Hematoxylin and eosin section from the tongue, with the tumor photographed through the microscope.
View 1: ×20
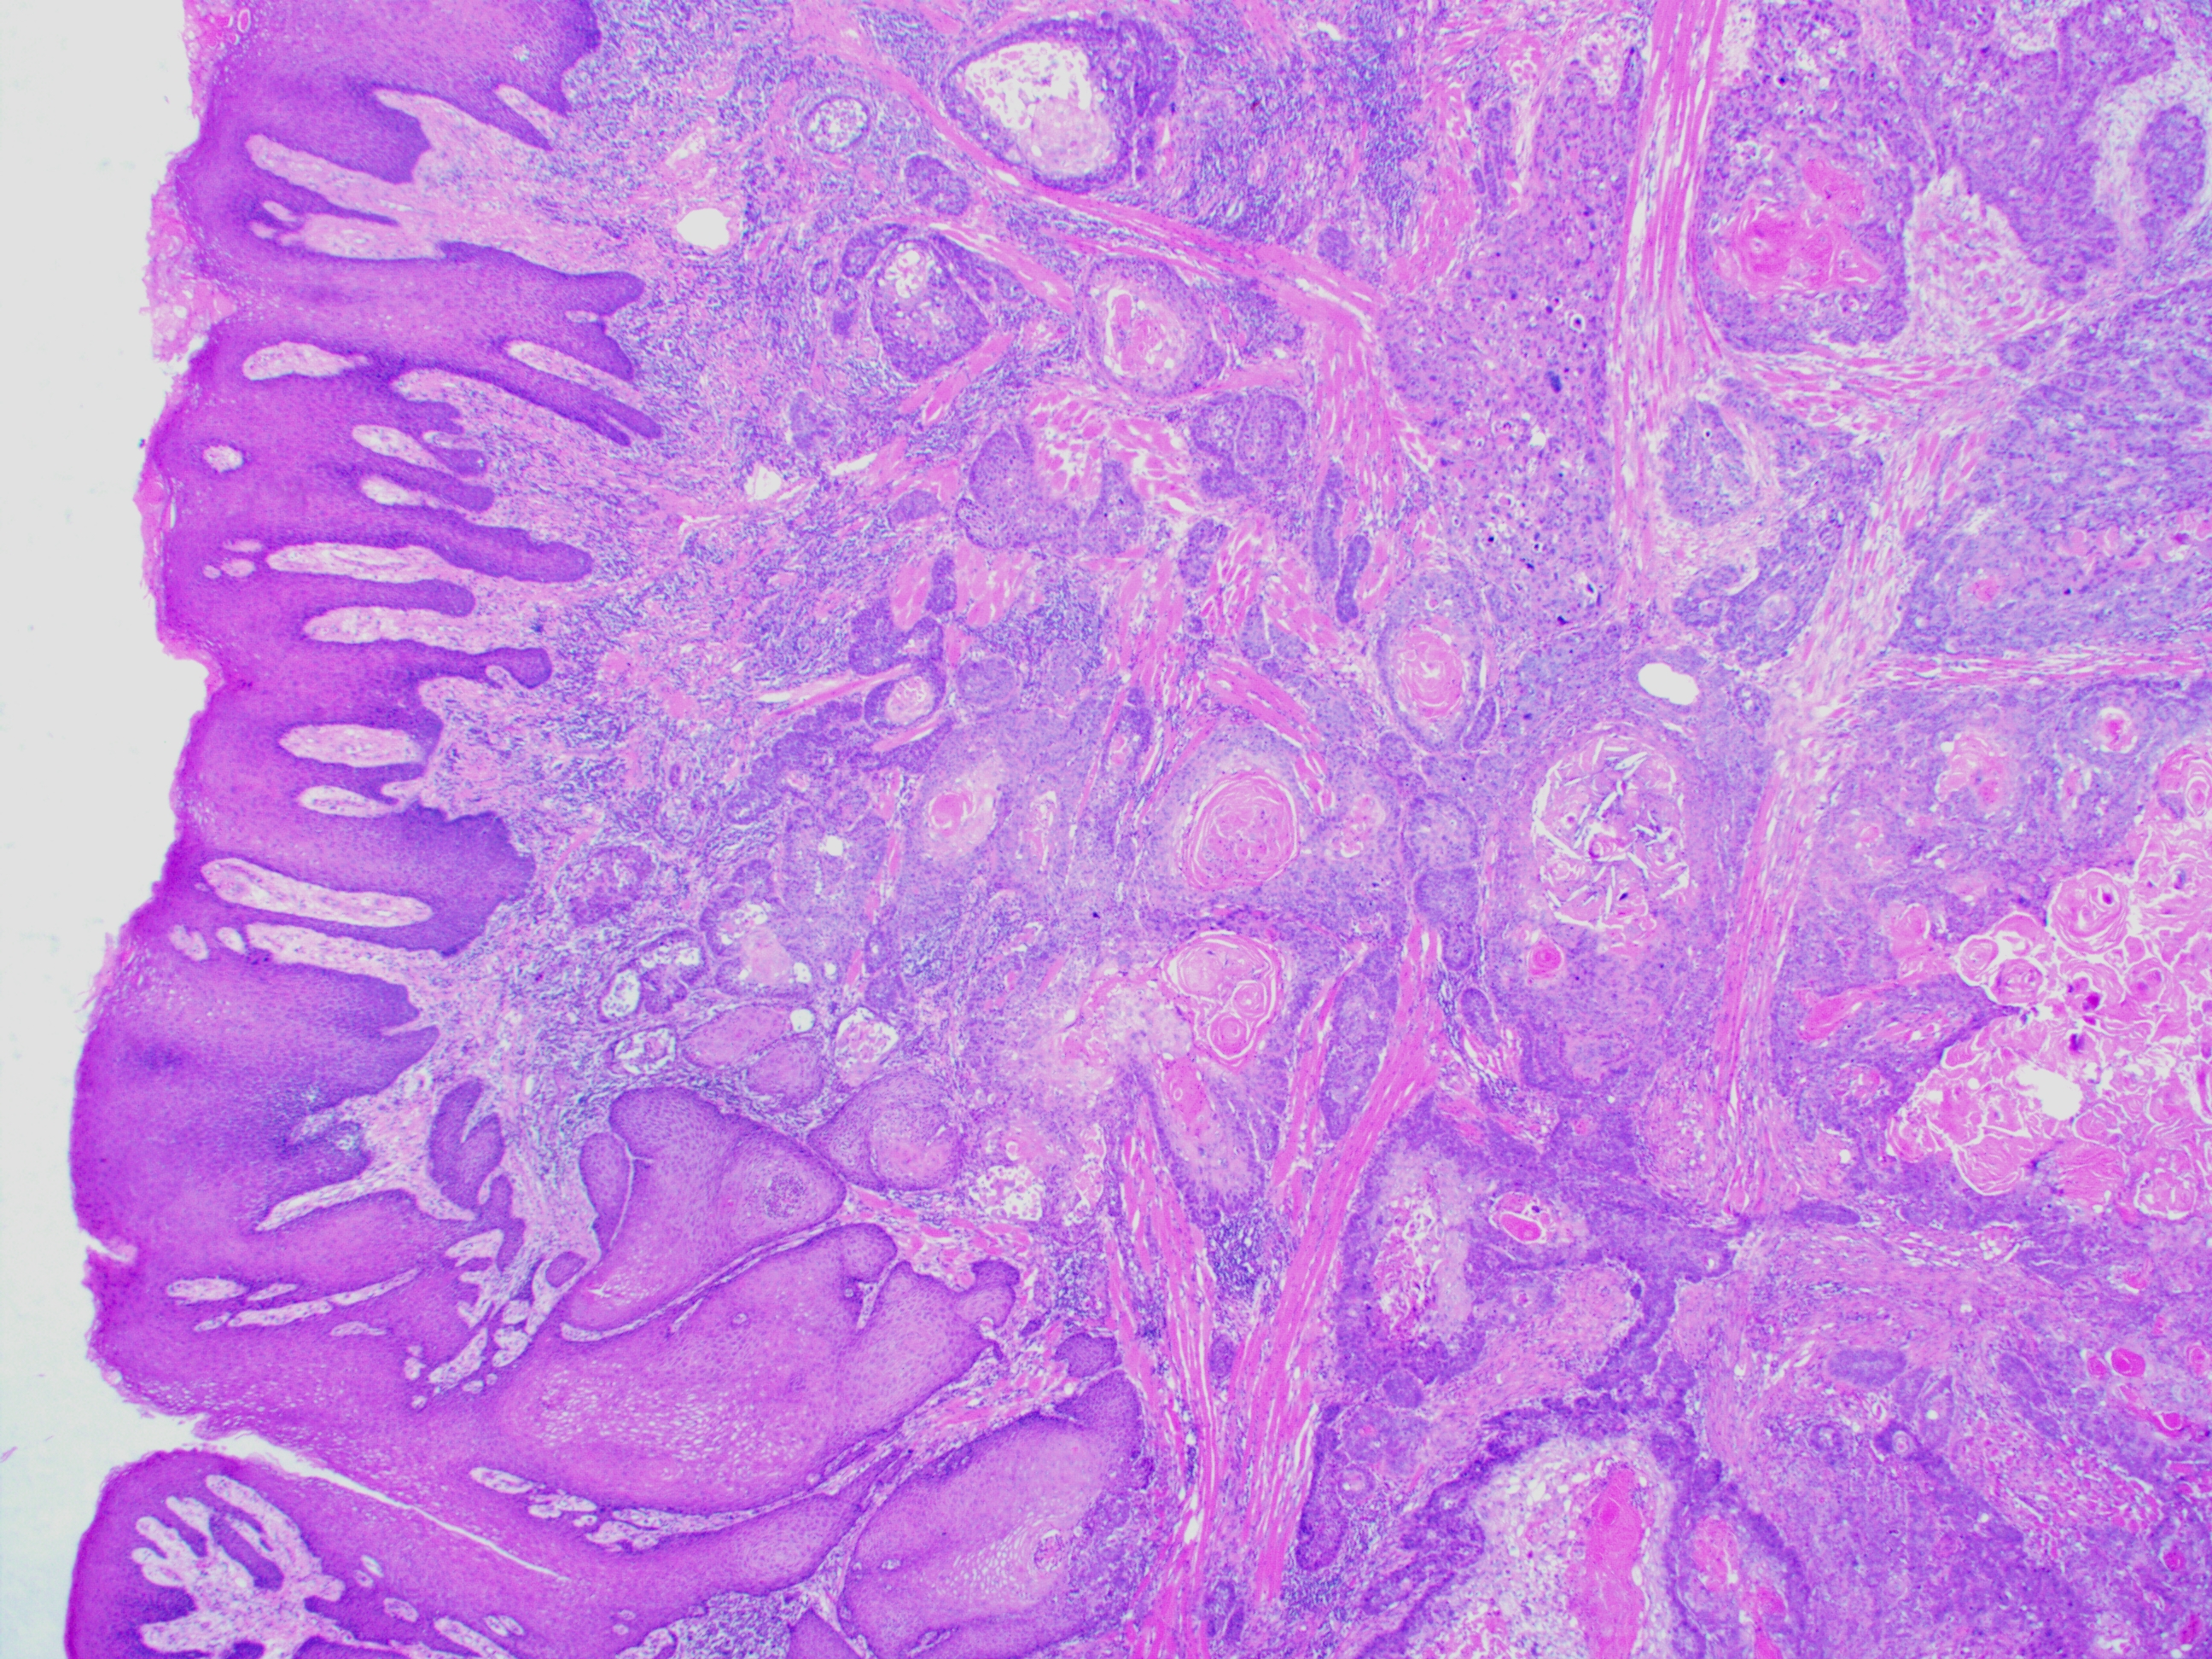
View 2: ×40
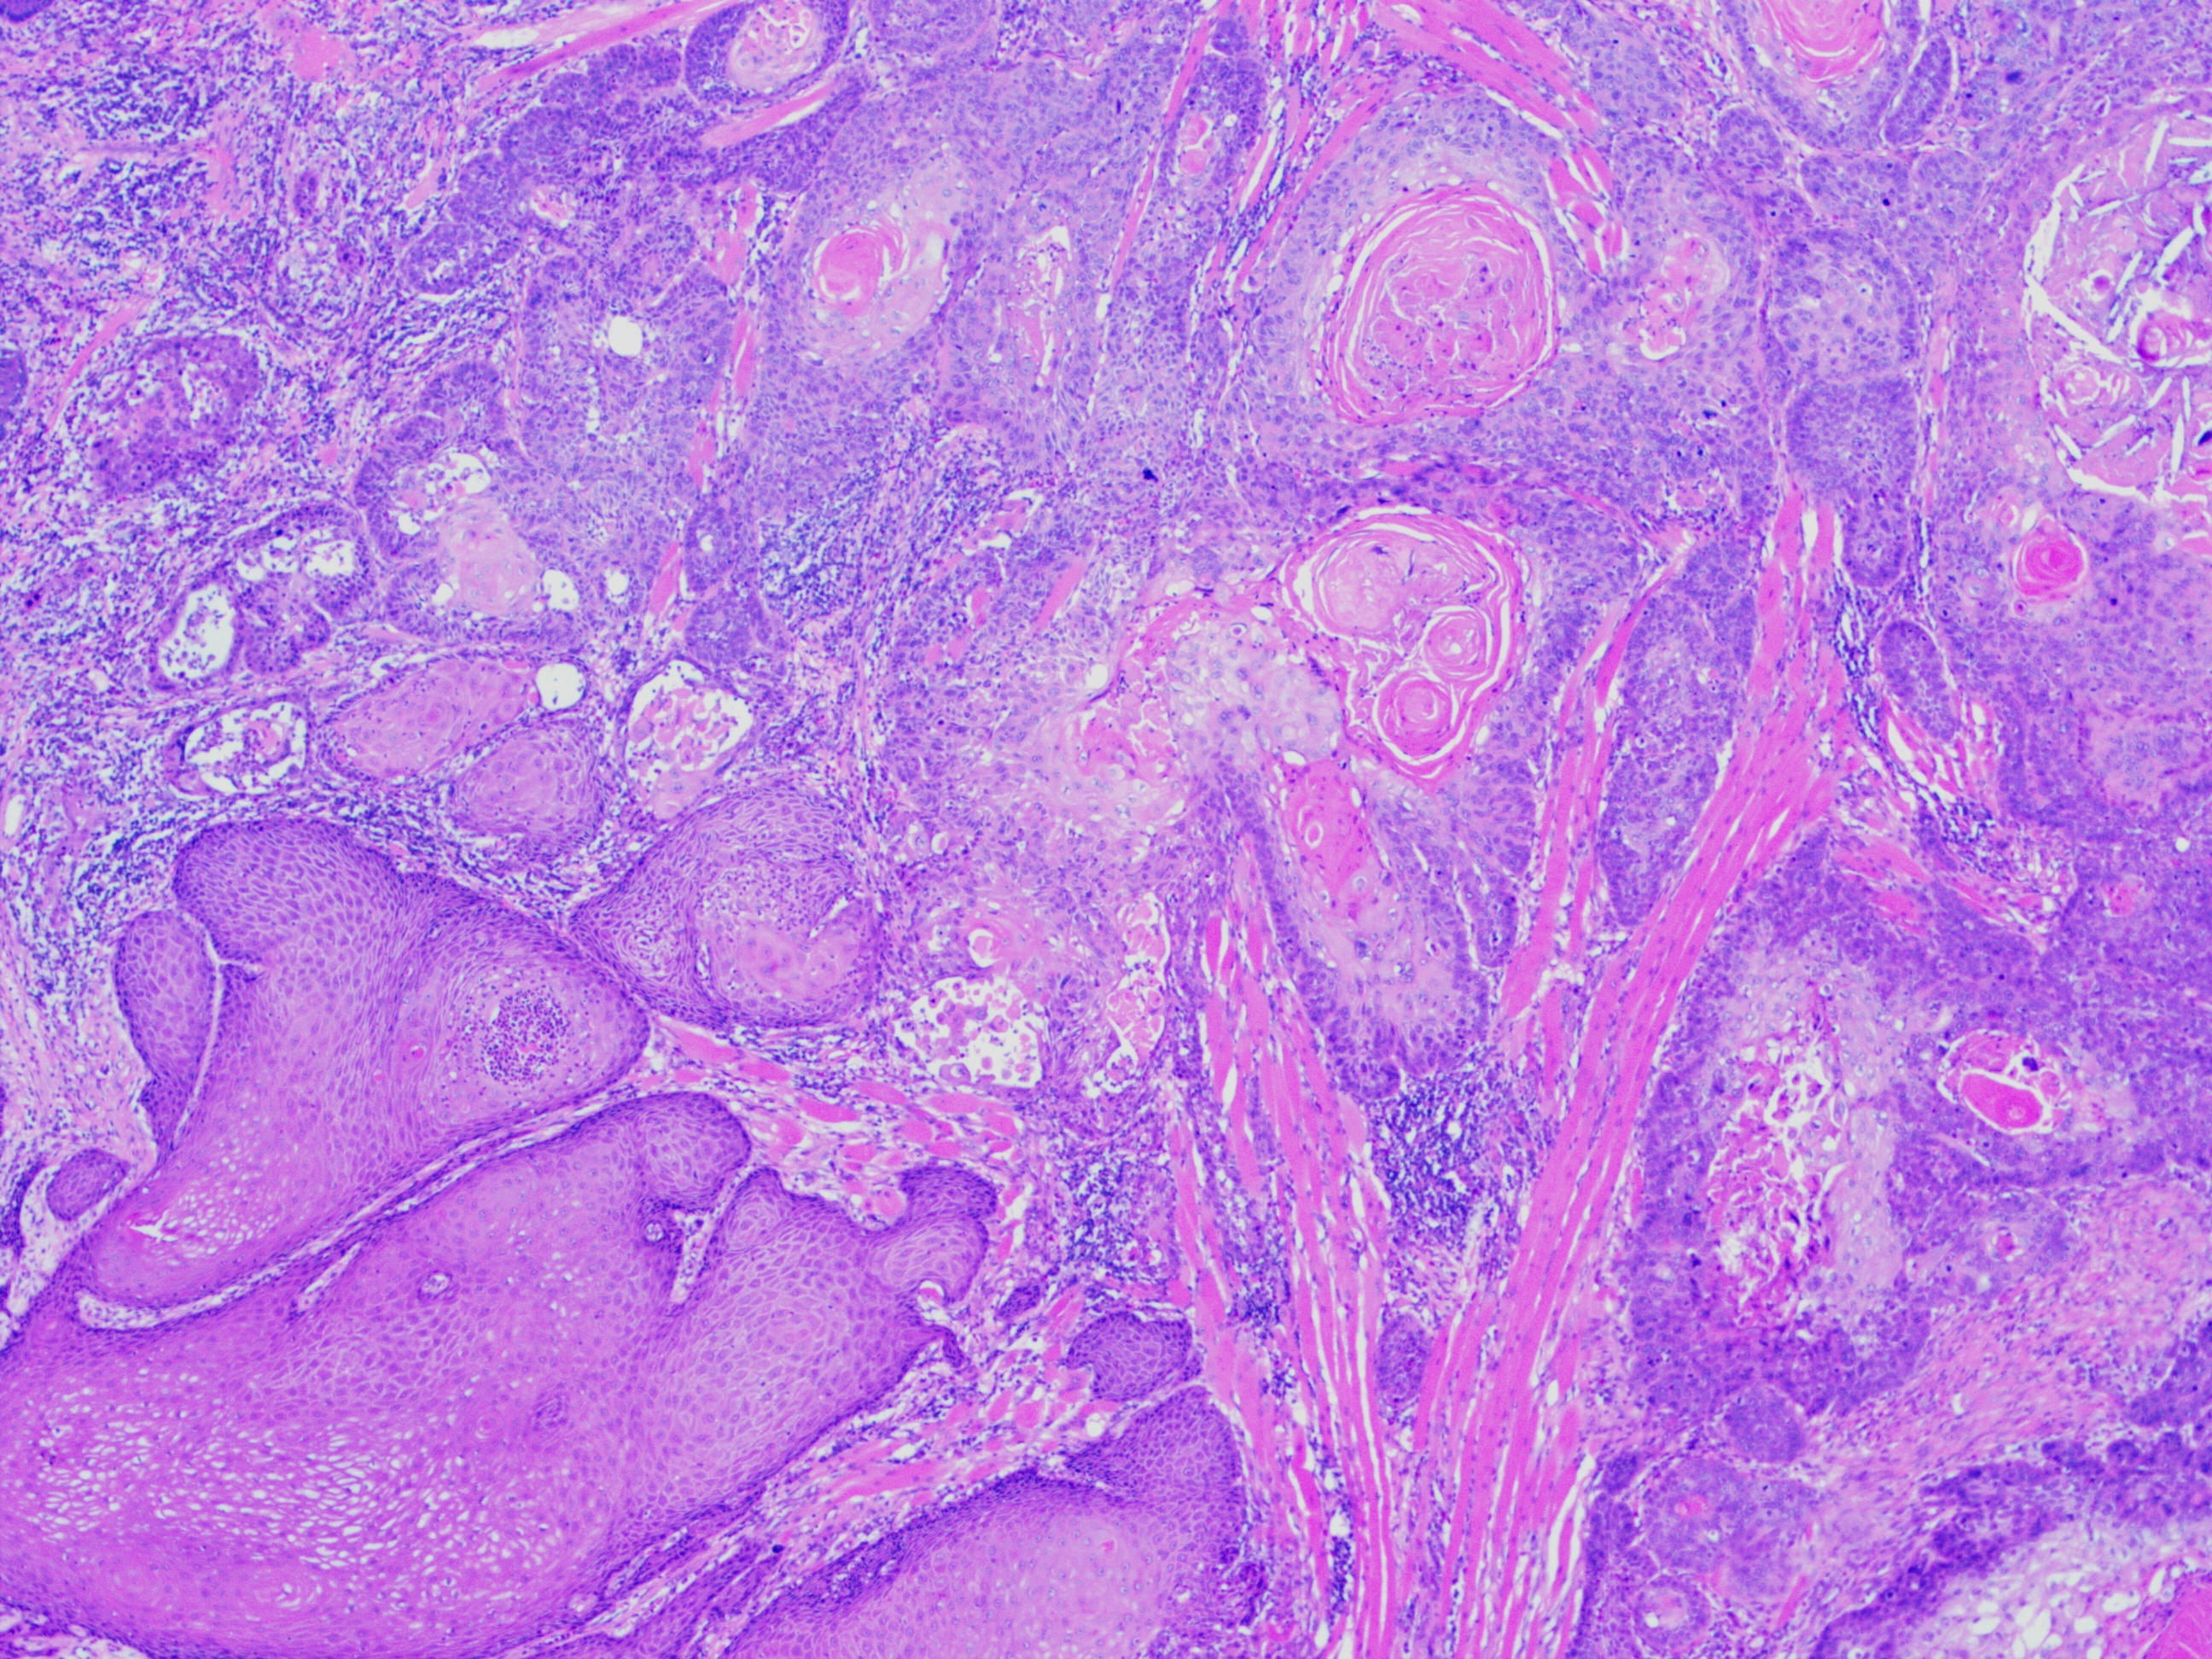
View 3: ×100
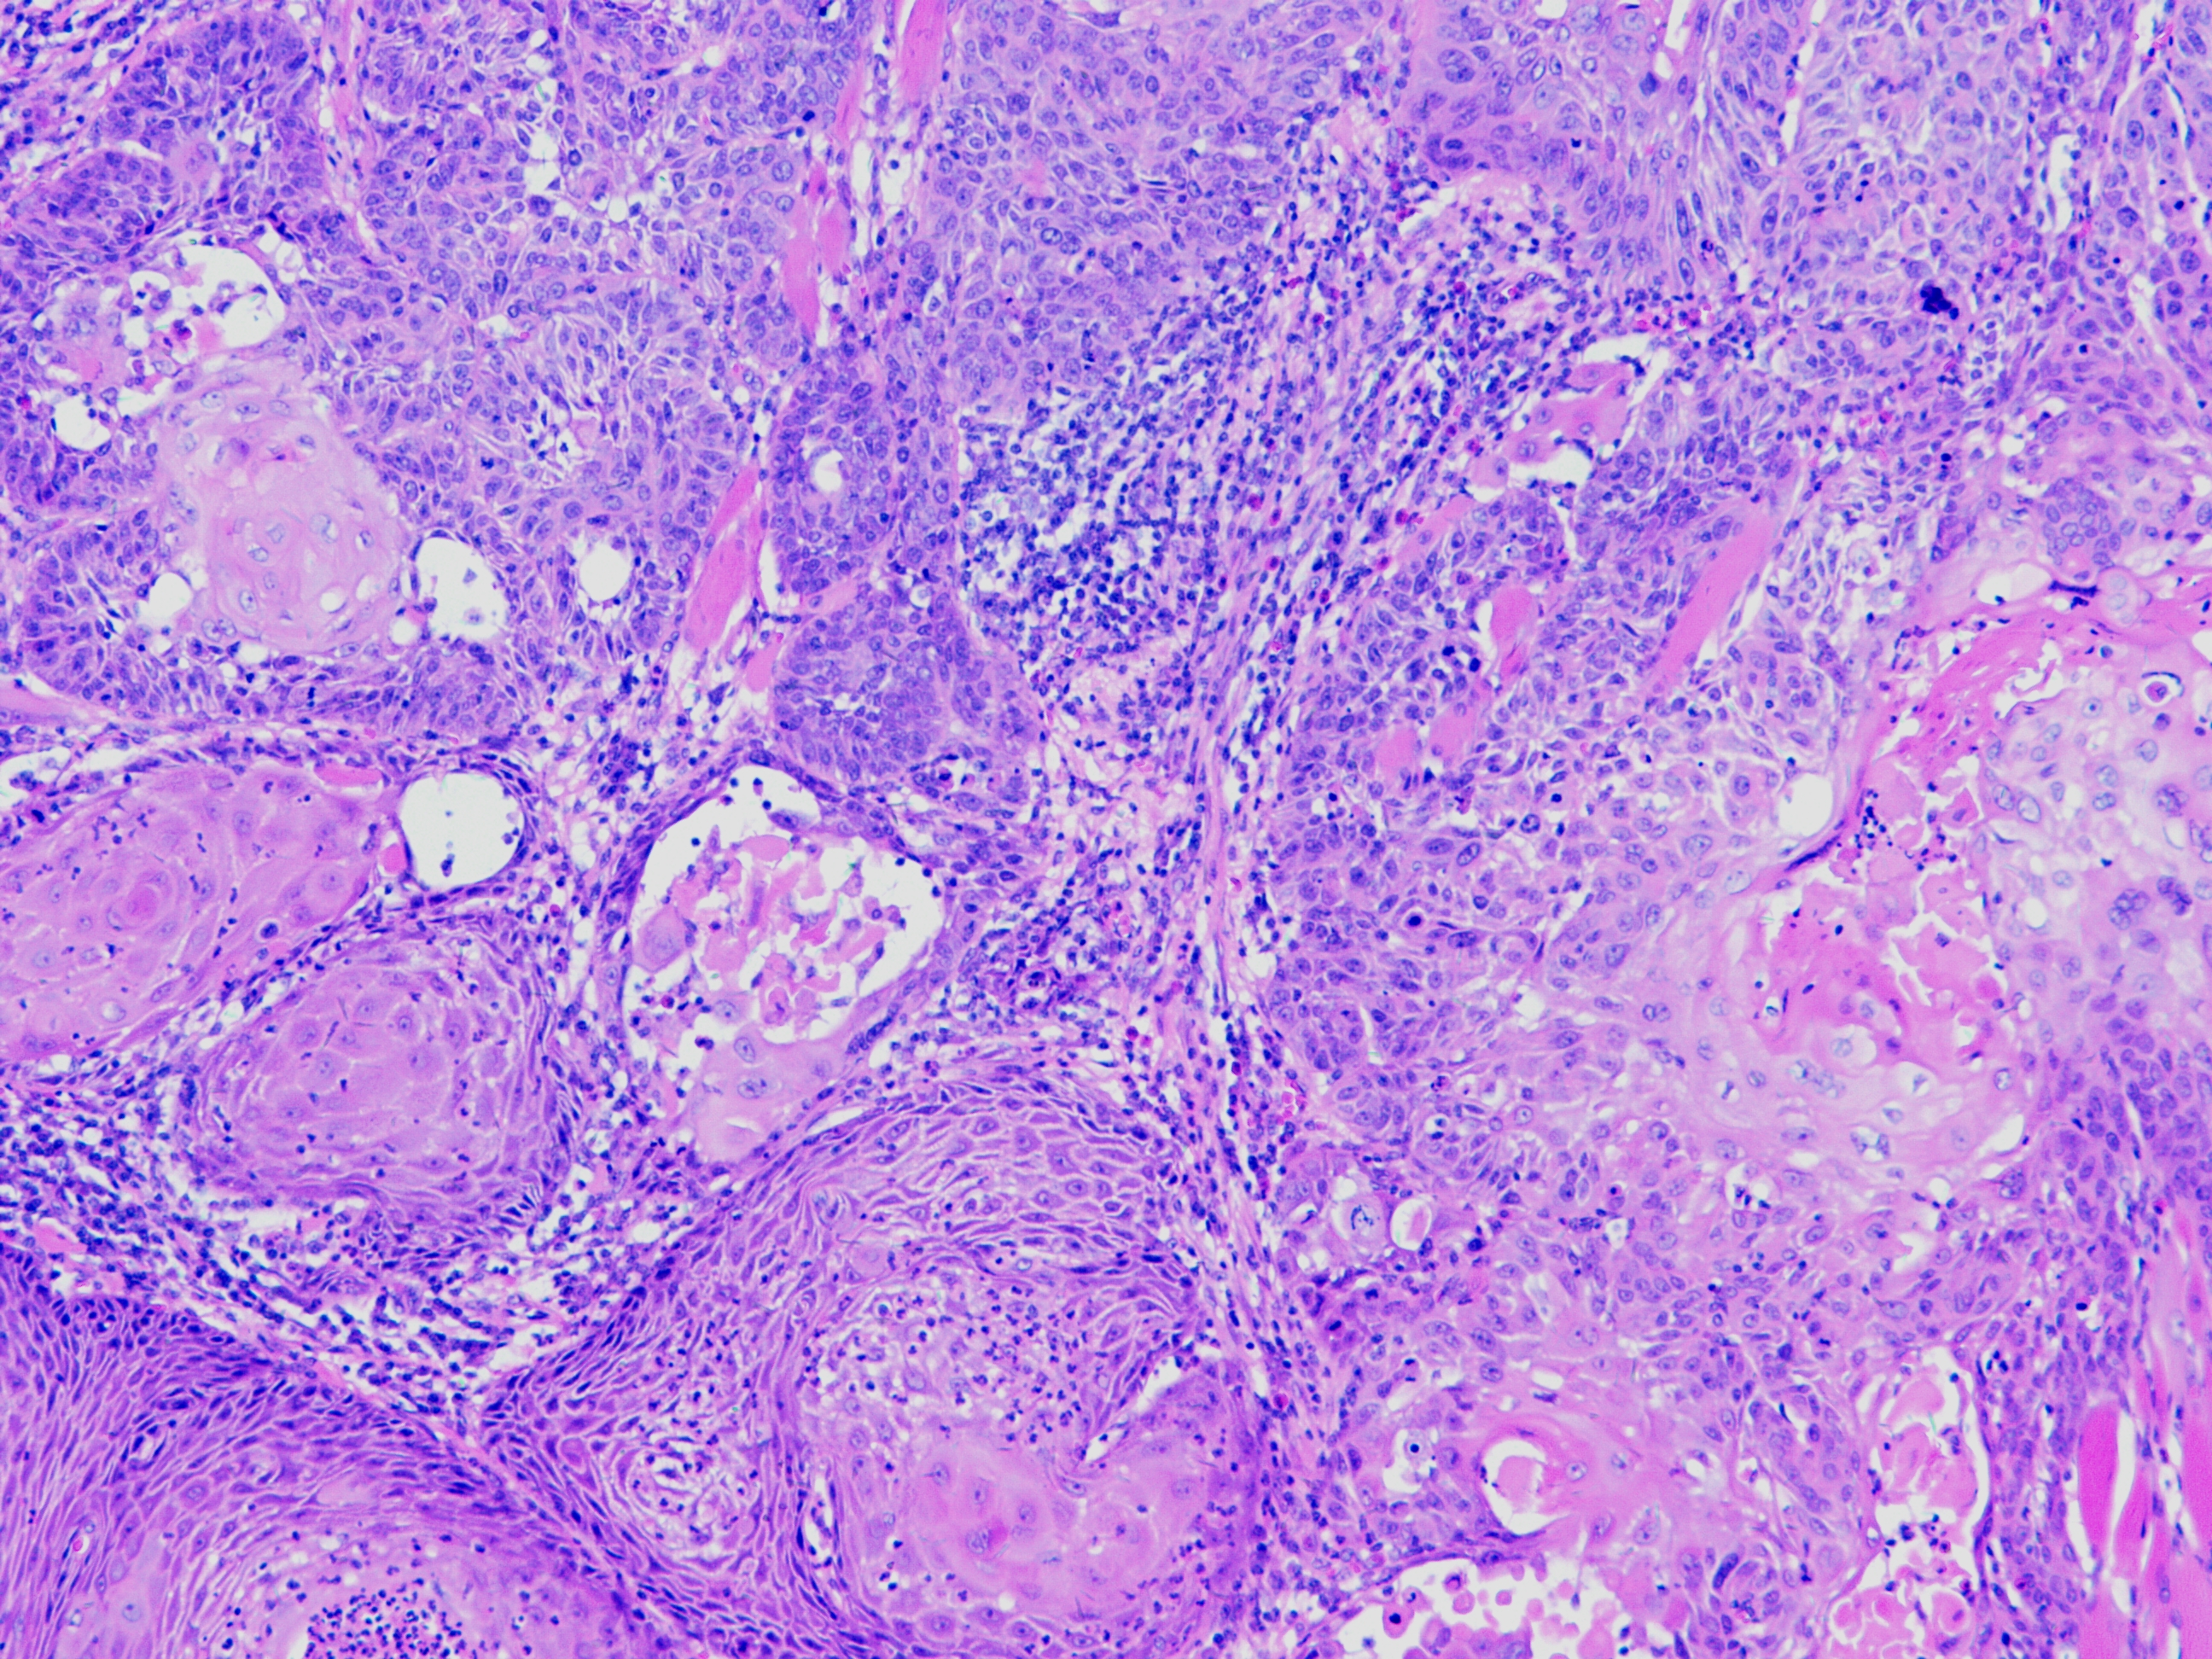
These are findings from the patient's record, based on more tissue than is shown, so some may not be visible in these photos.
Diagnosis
Moderately differentiated squamous cell carcinoma (G2).
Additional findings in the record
The record shows no vascular invasion, perineural invasion or lymph node metastasis. The surgical margin was recorded as negative.